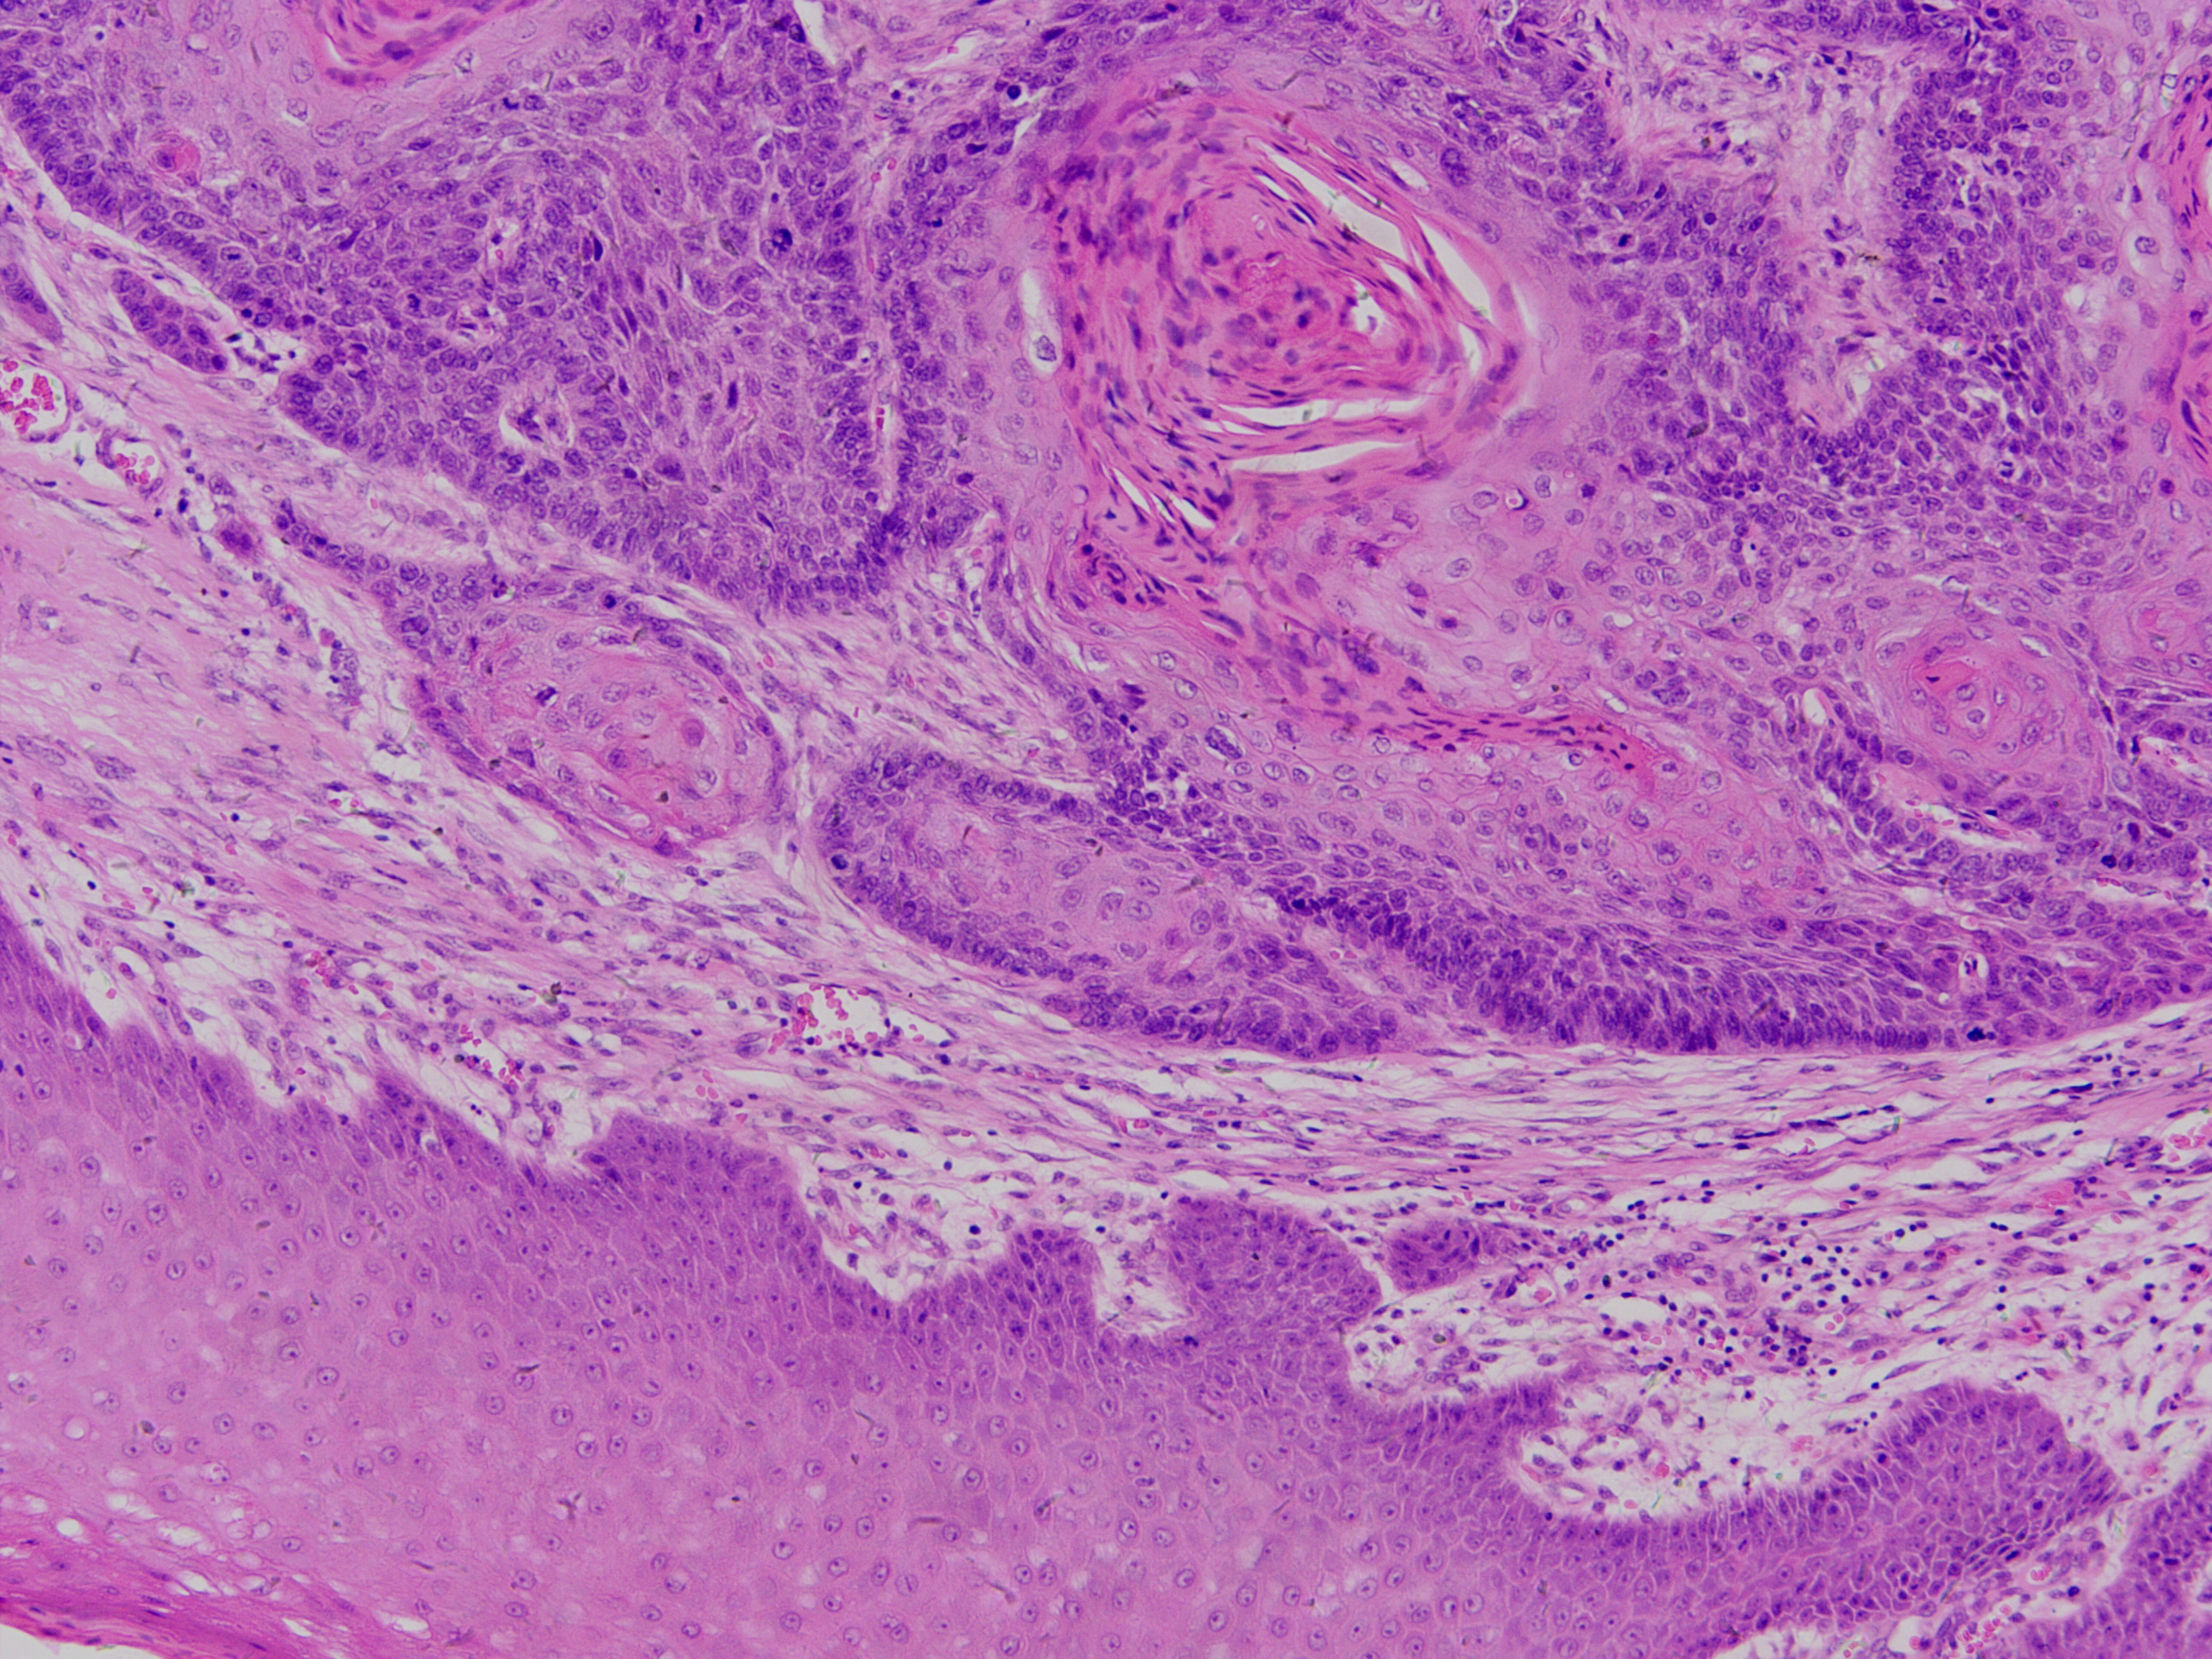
Figure 1. H&E, ×100.
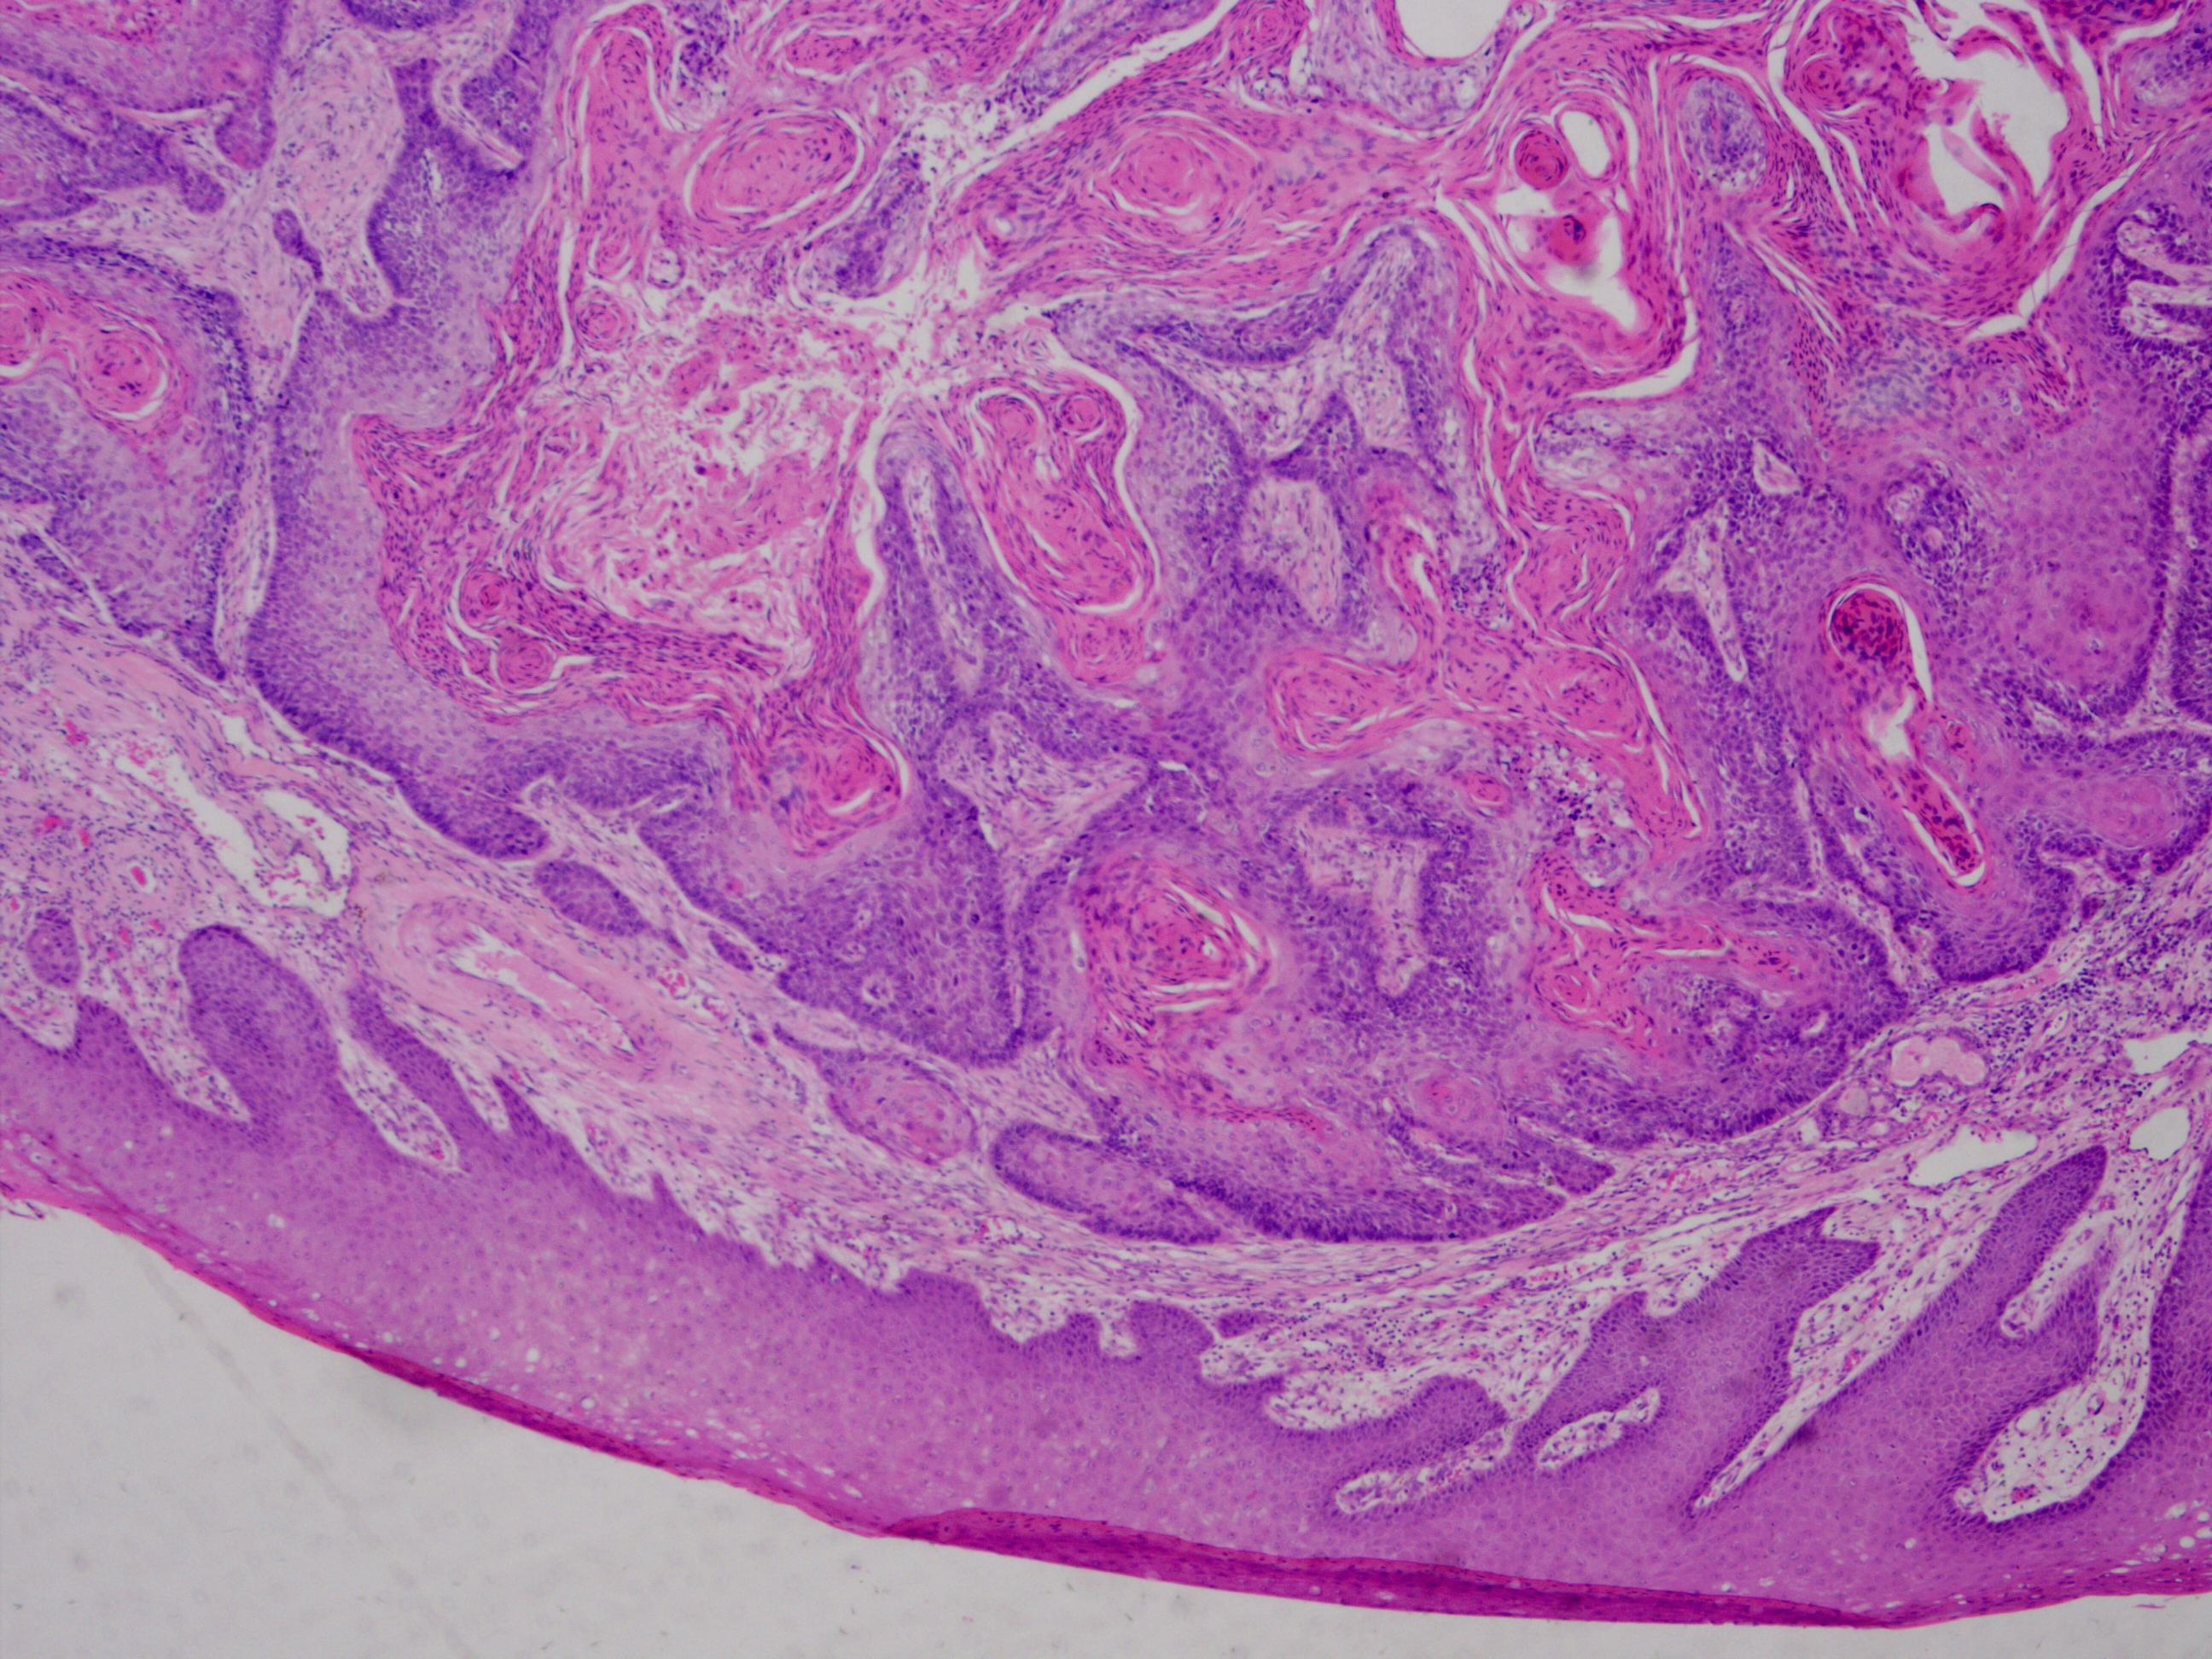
Figure 2. H&E, ×40.
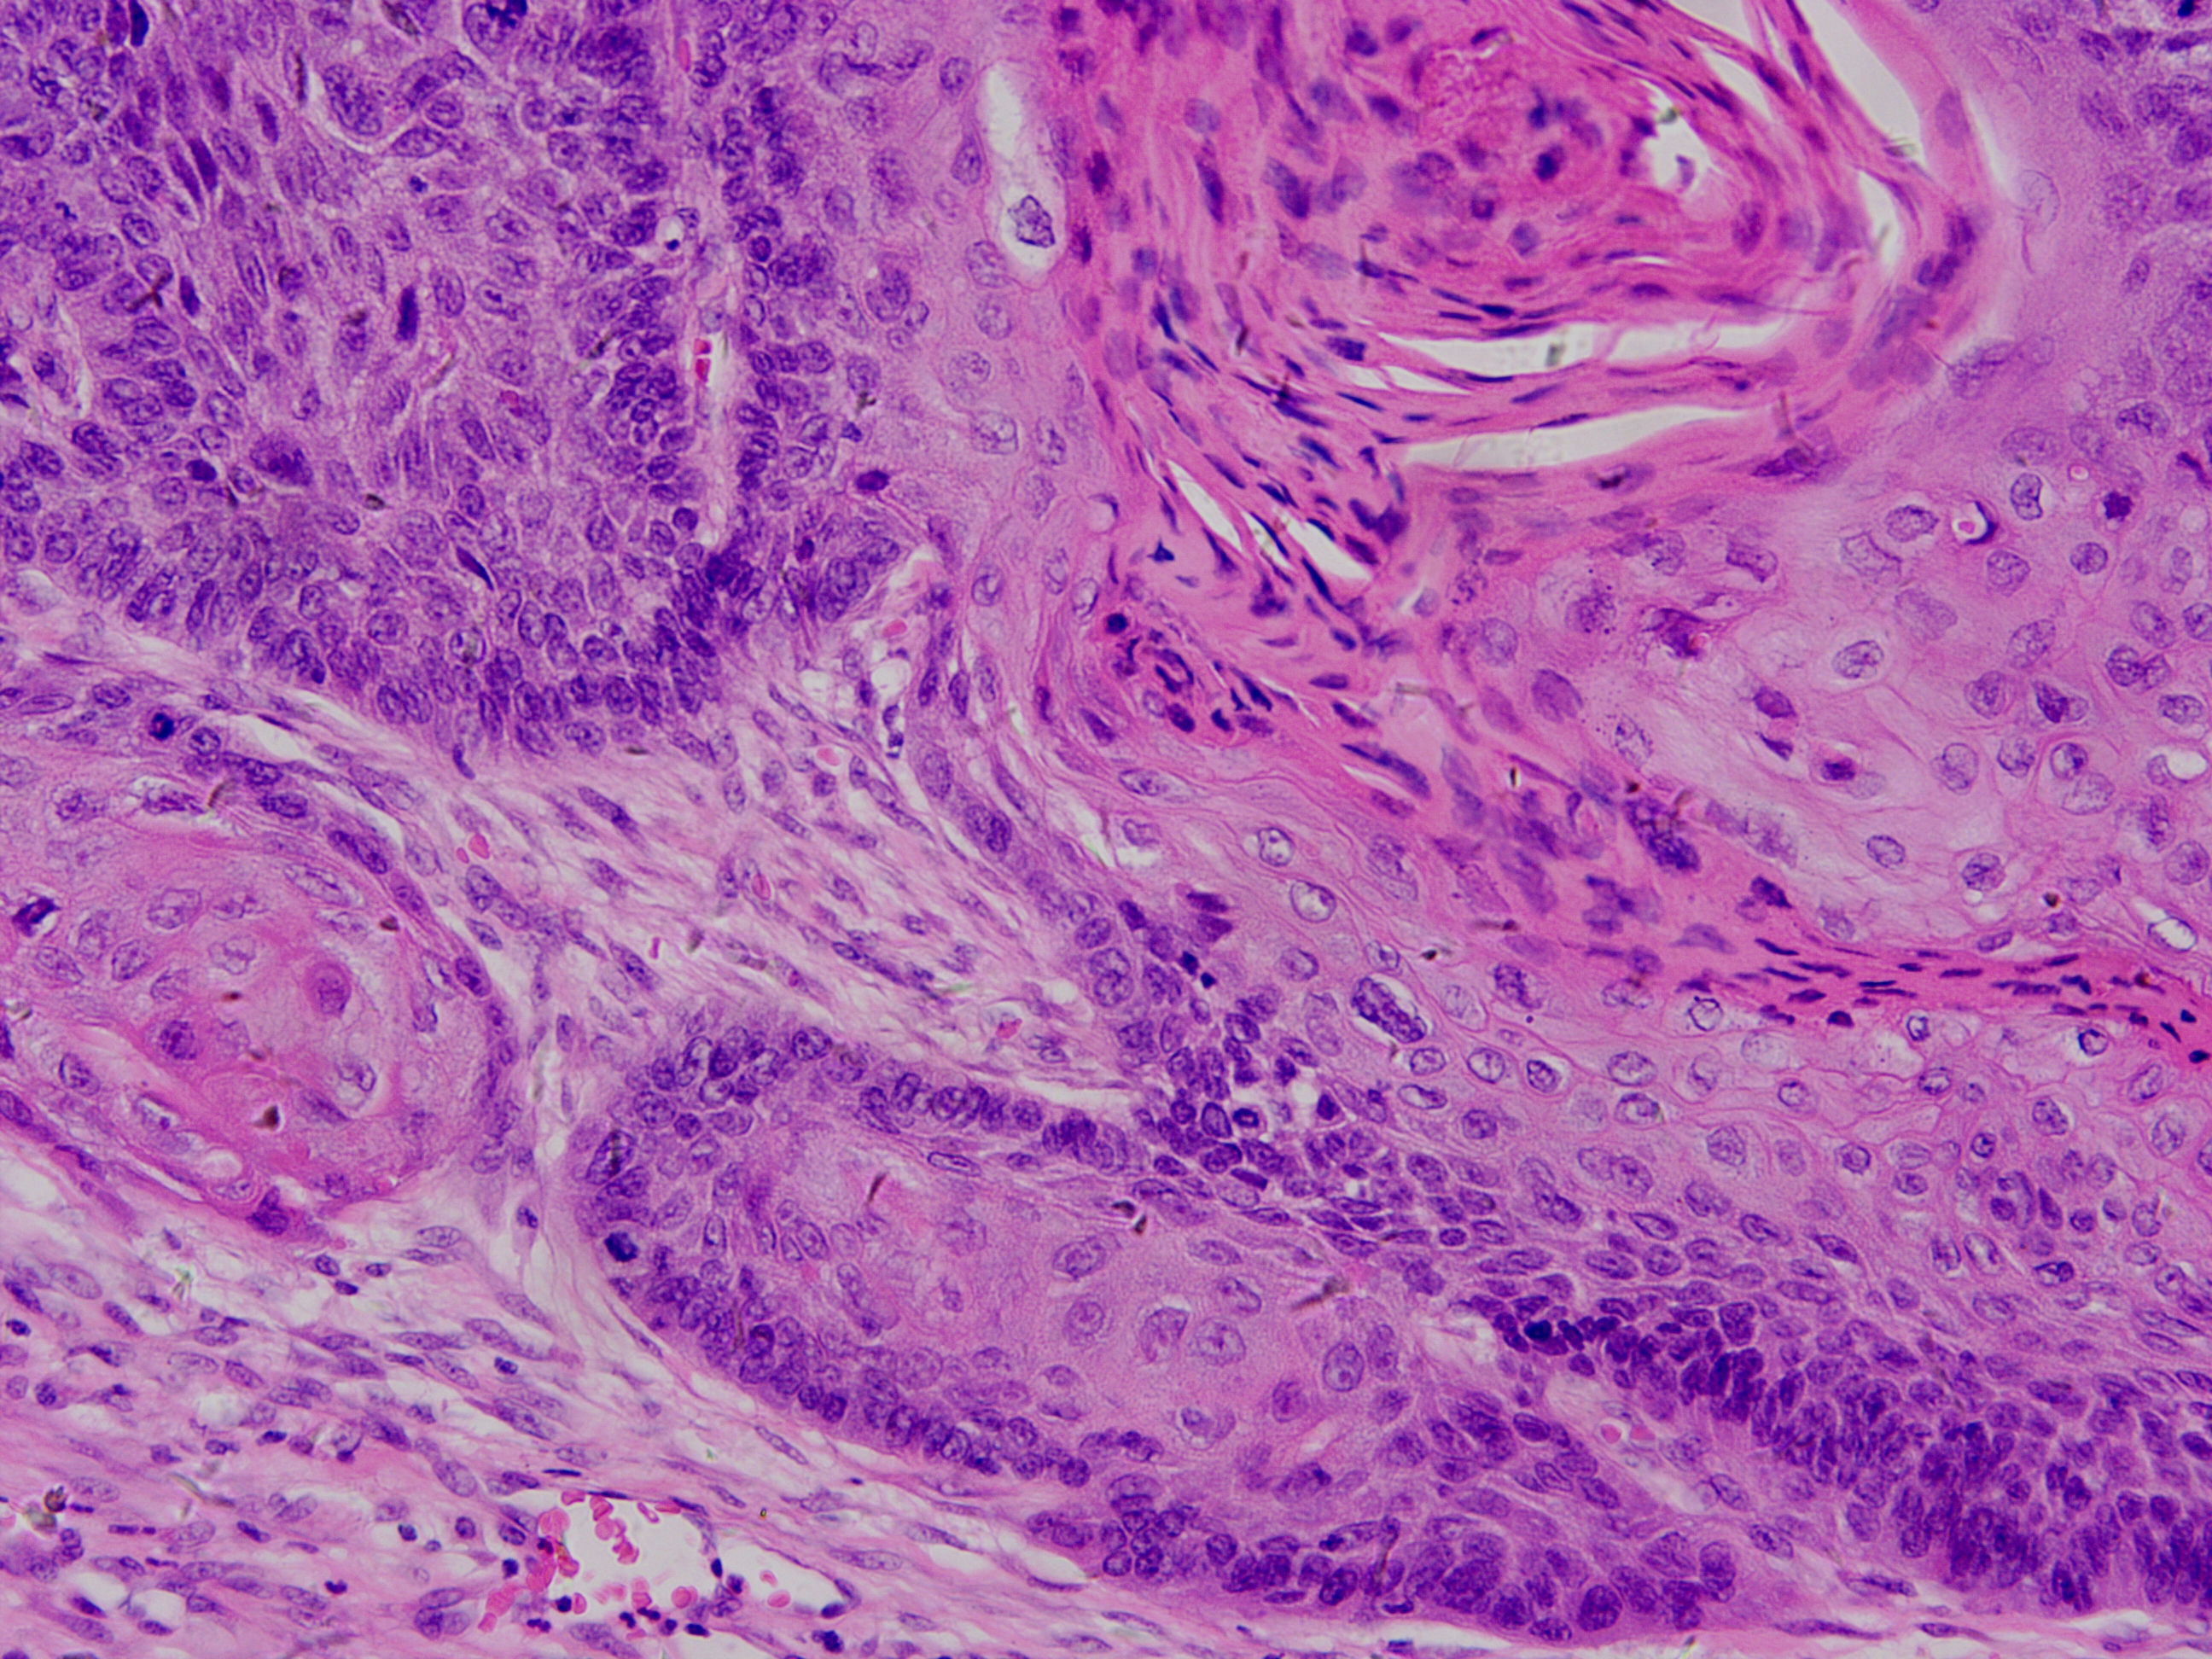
Figure 3. H&E, ×200.
Histology of a lesion of the floor of the mouth (H&E). The pathologist photographed the lesion.
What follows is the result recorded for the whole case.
The recorded diagnosis is moderately differentiated squamous cell carcinoma of the floor of the mouth.